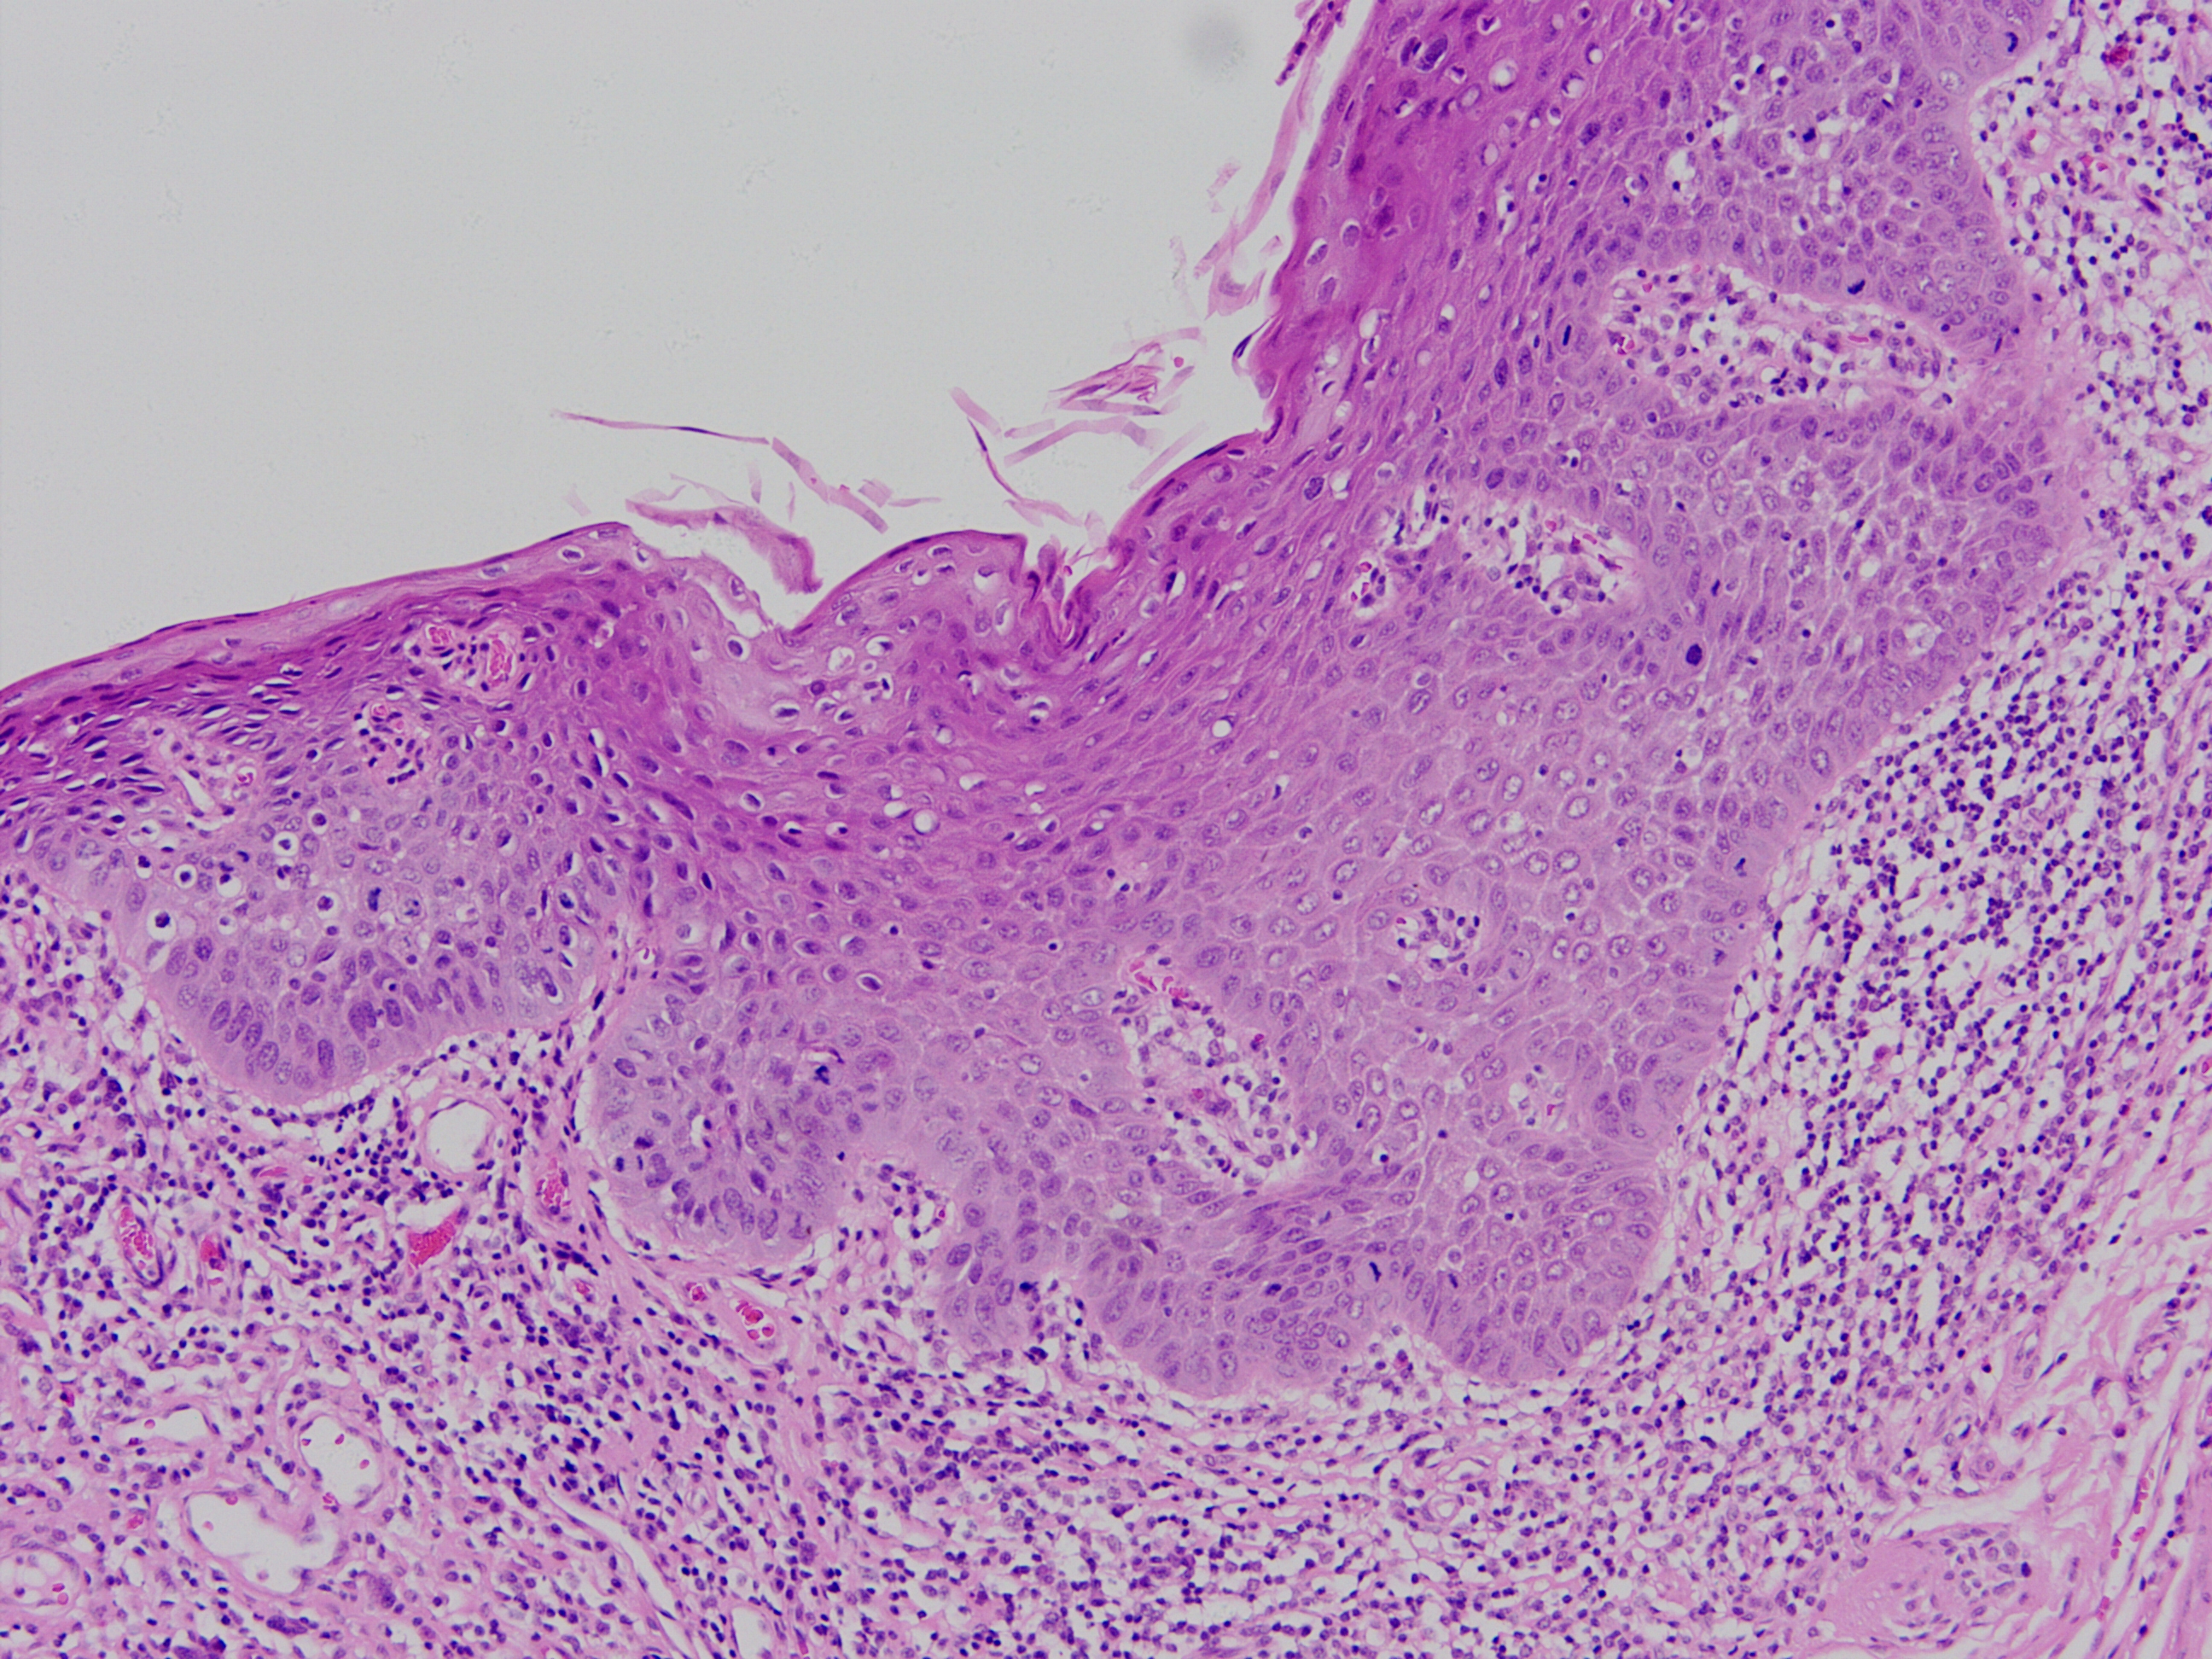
Above: 10× objective.
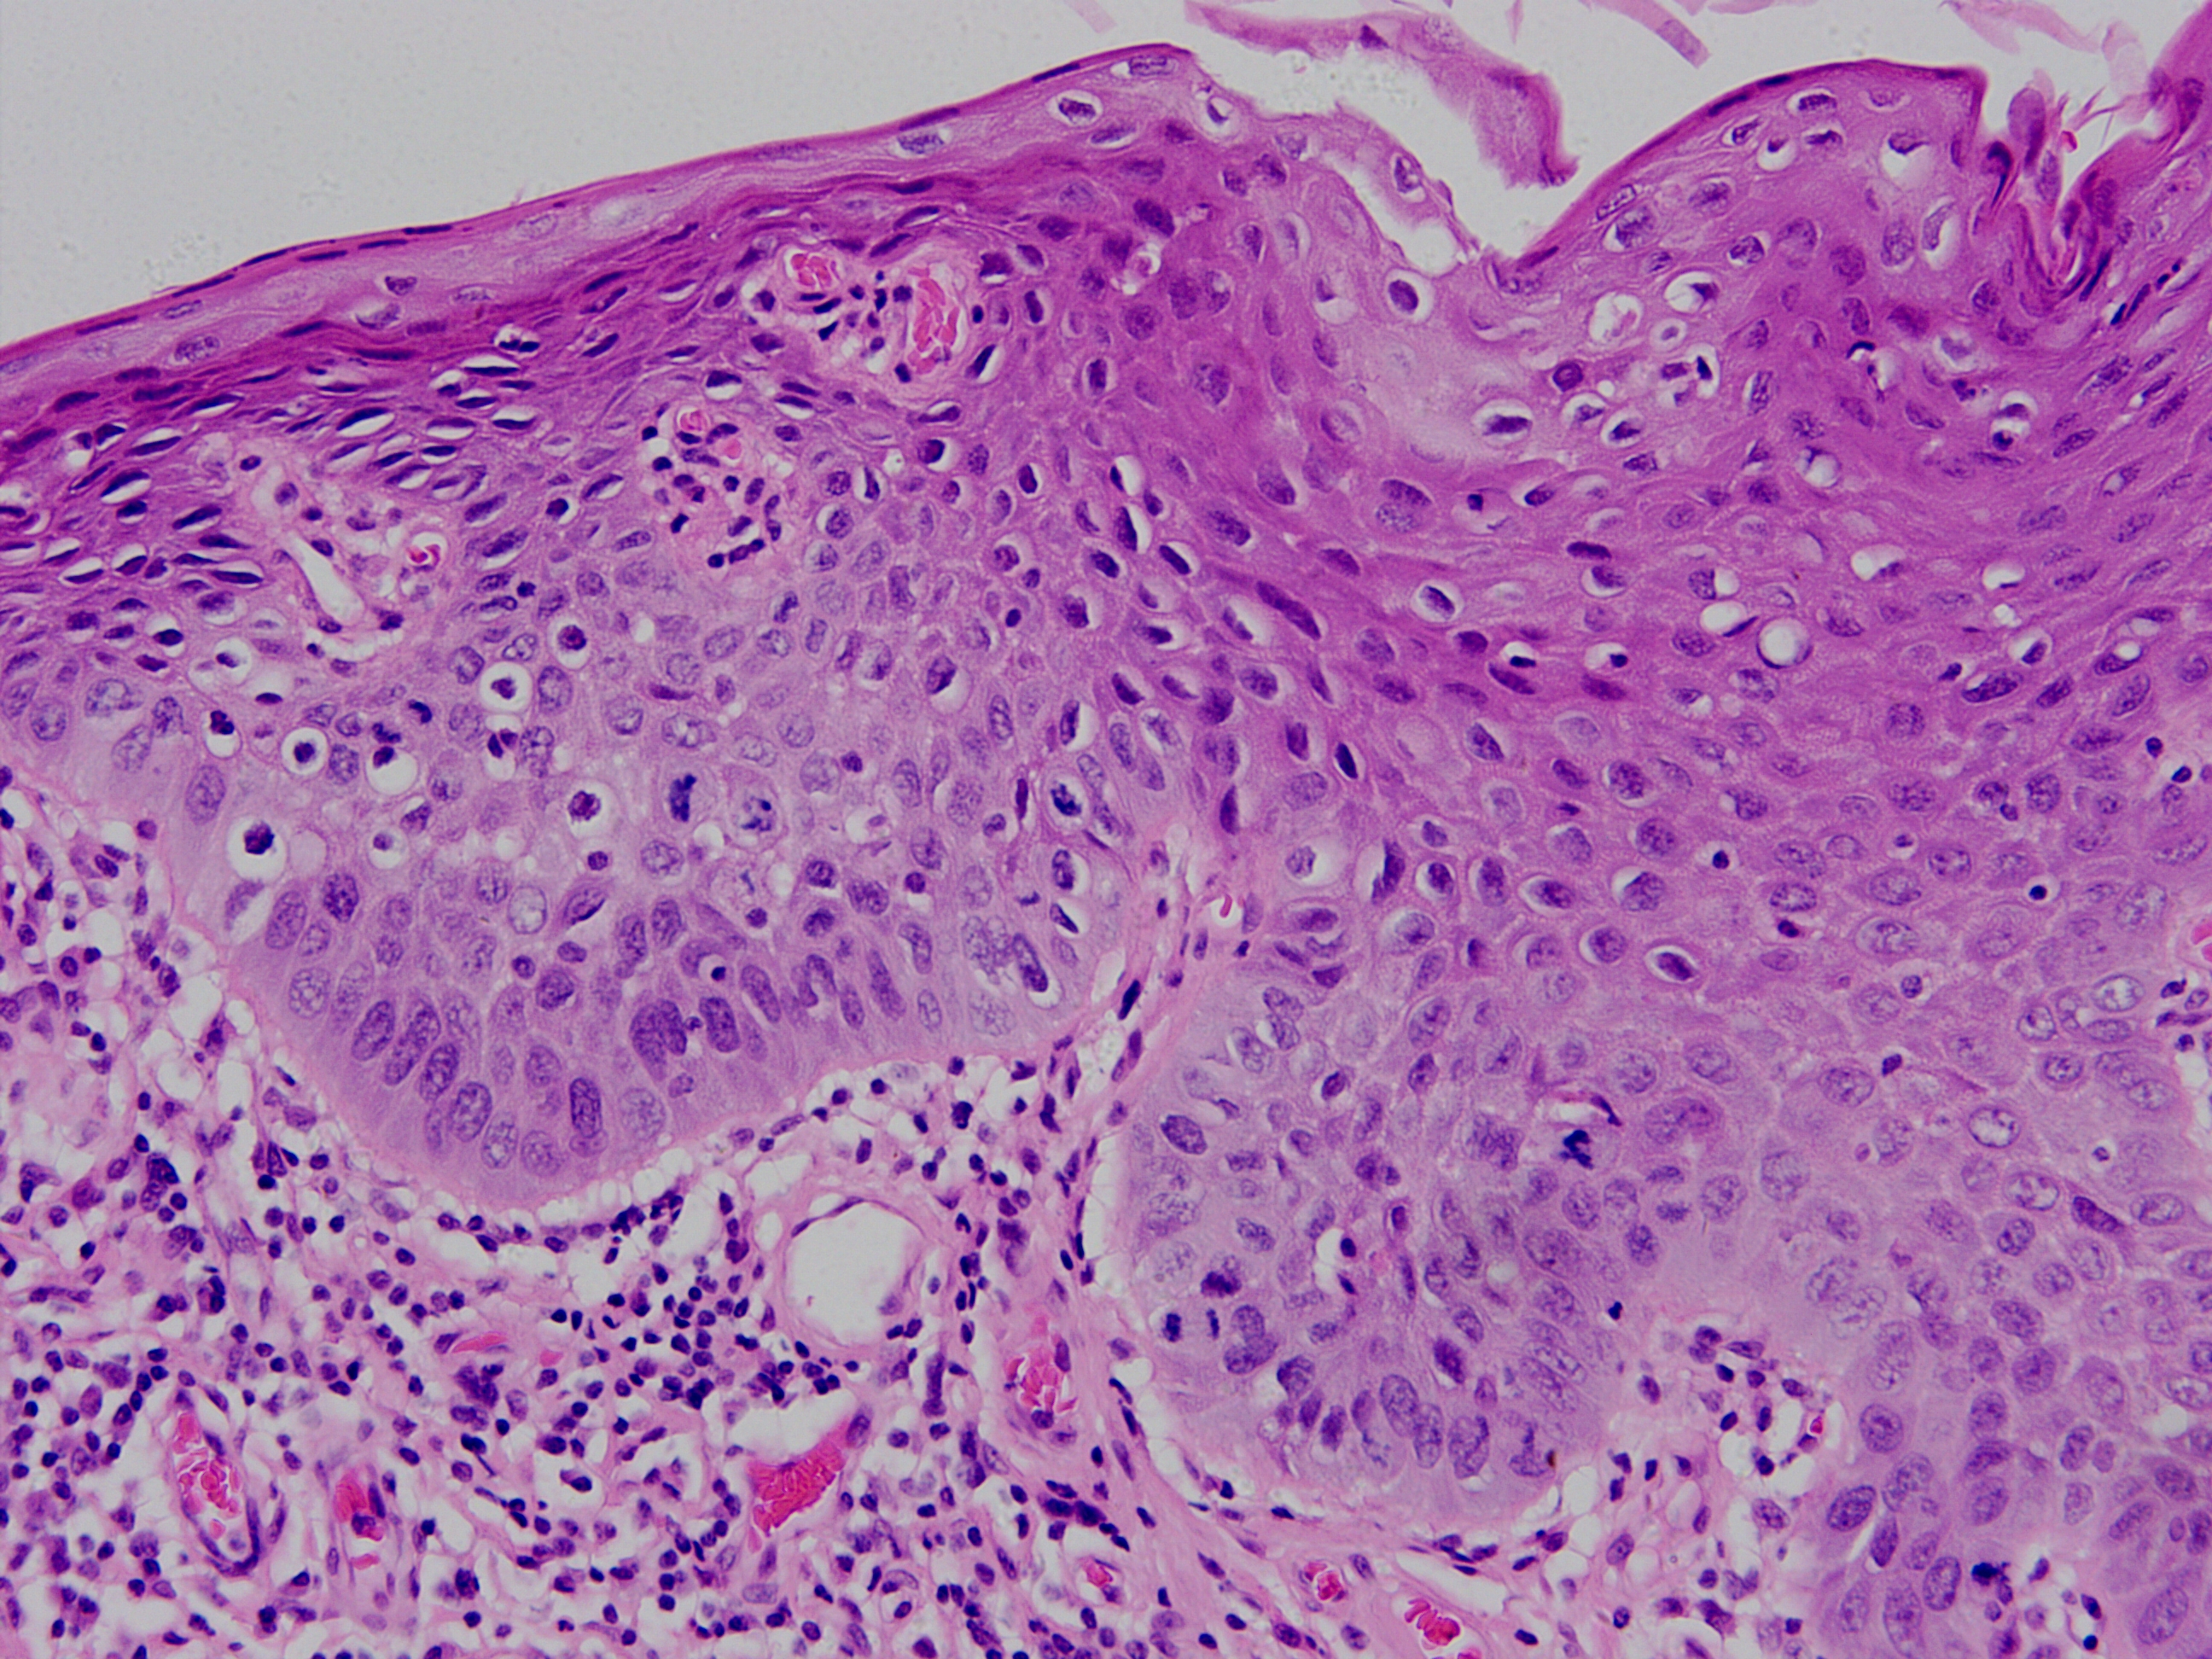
Above: 20× objective.
H&E section from the tongue showing the tumor core.
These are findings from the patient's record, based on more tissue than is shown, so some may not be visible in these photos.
The recorded diagnosis is squamous cell carcinoma (SCC), well differentiated. There is no record of perineural invasion, vascular invasion or metastasis to head and neck lymph nodes. The surgical margin was negative.